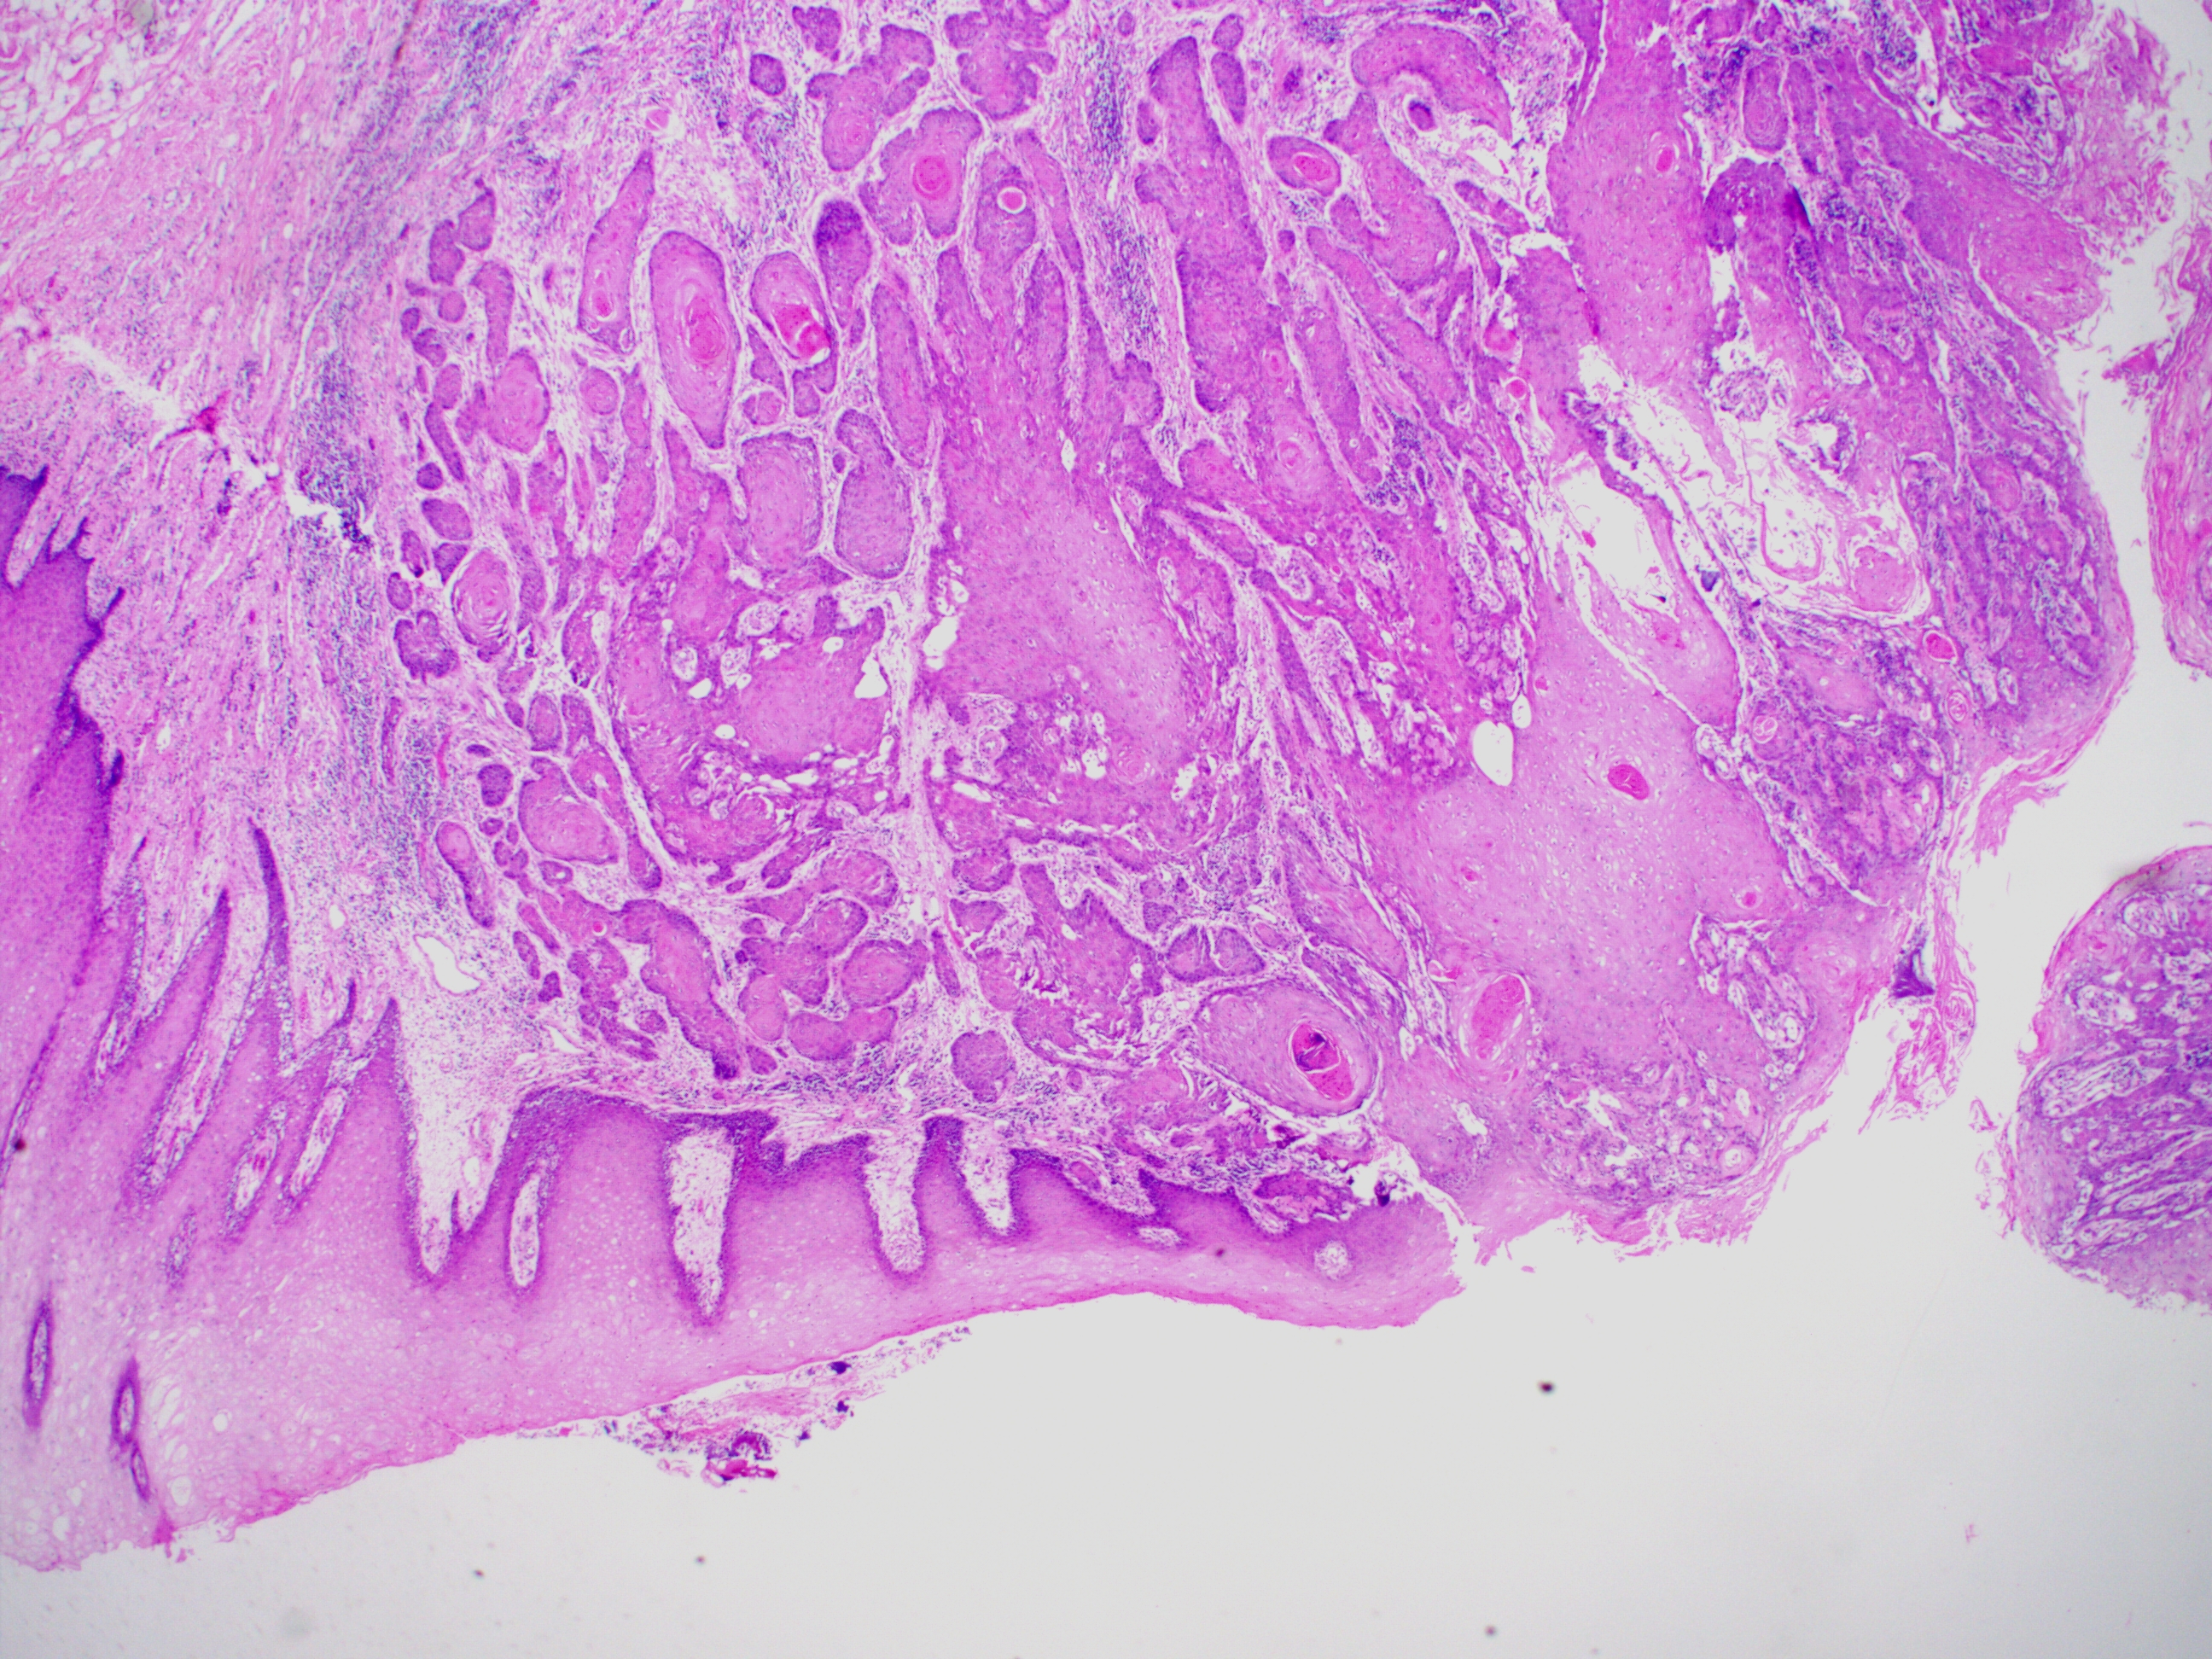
View 1: ×20.
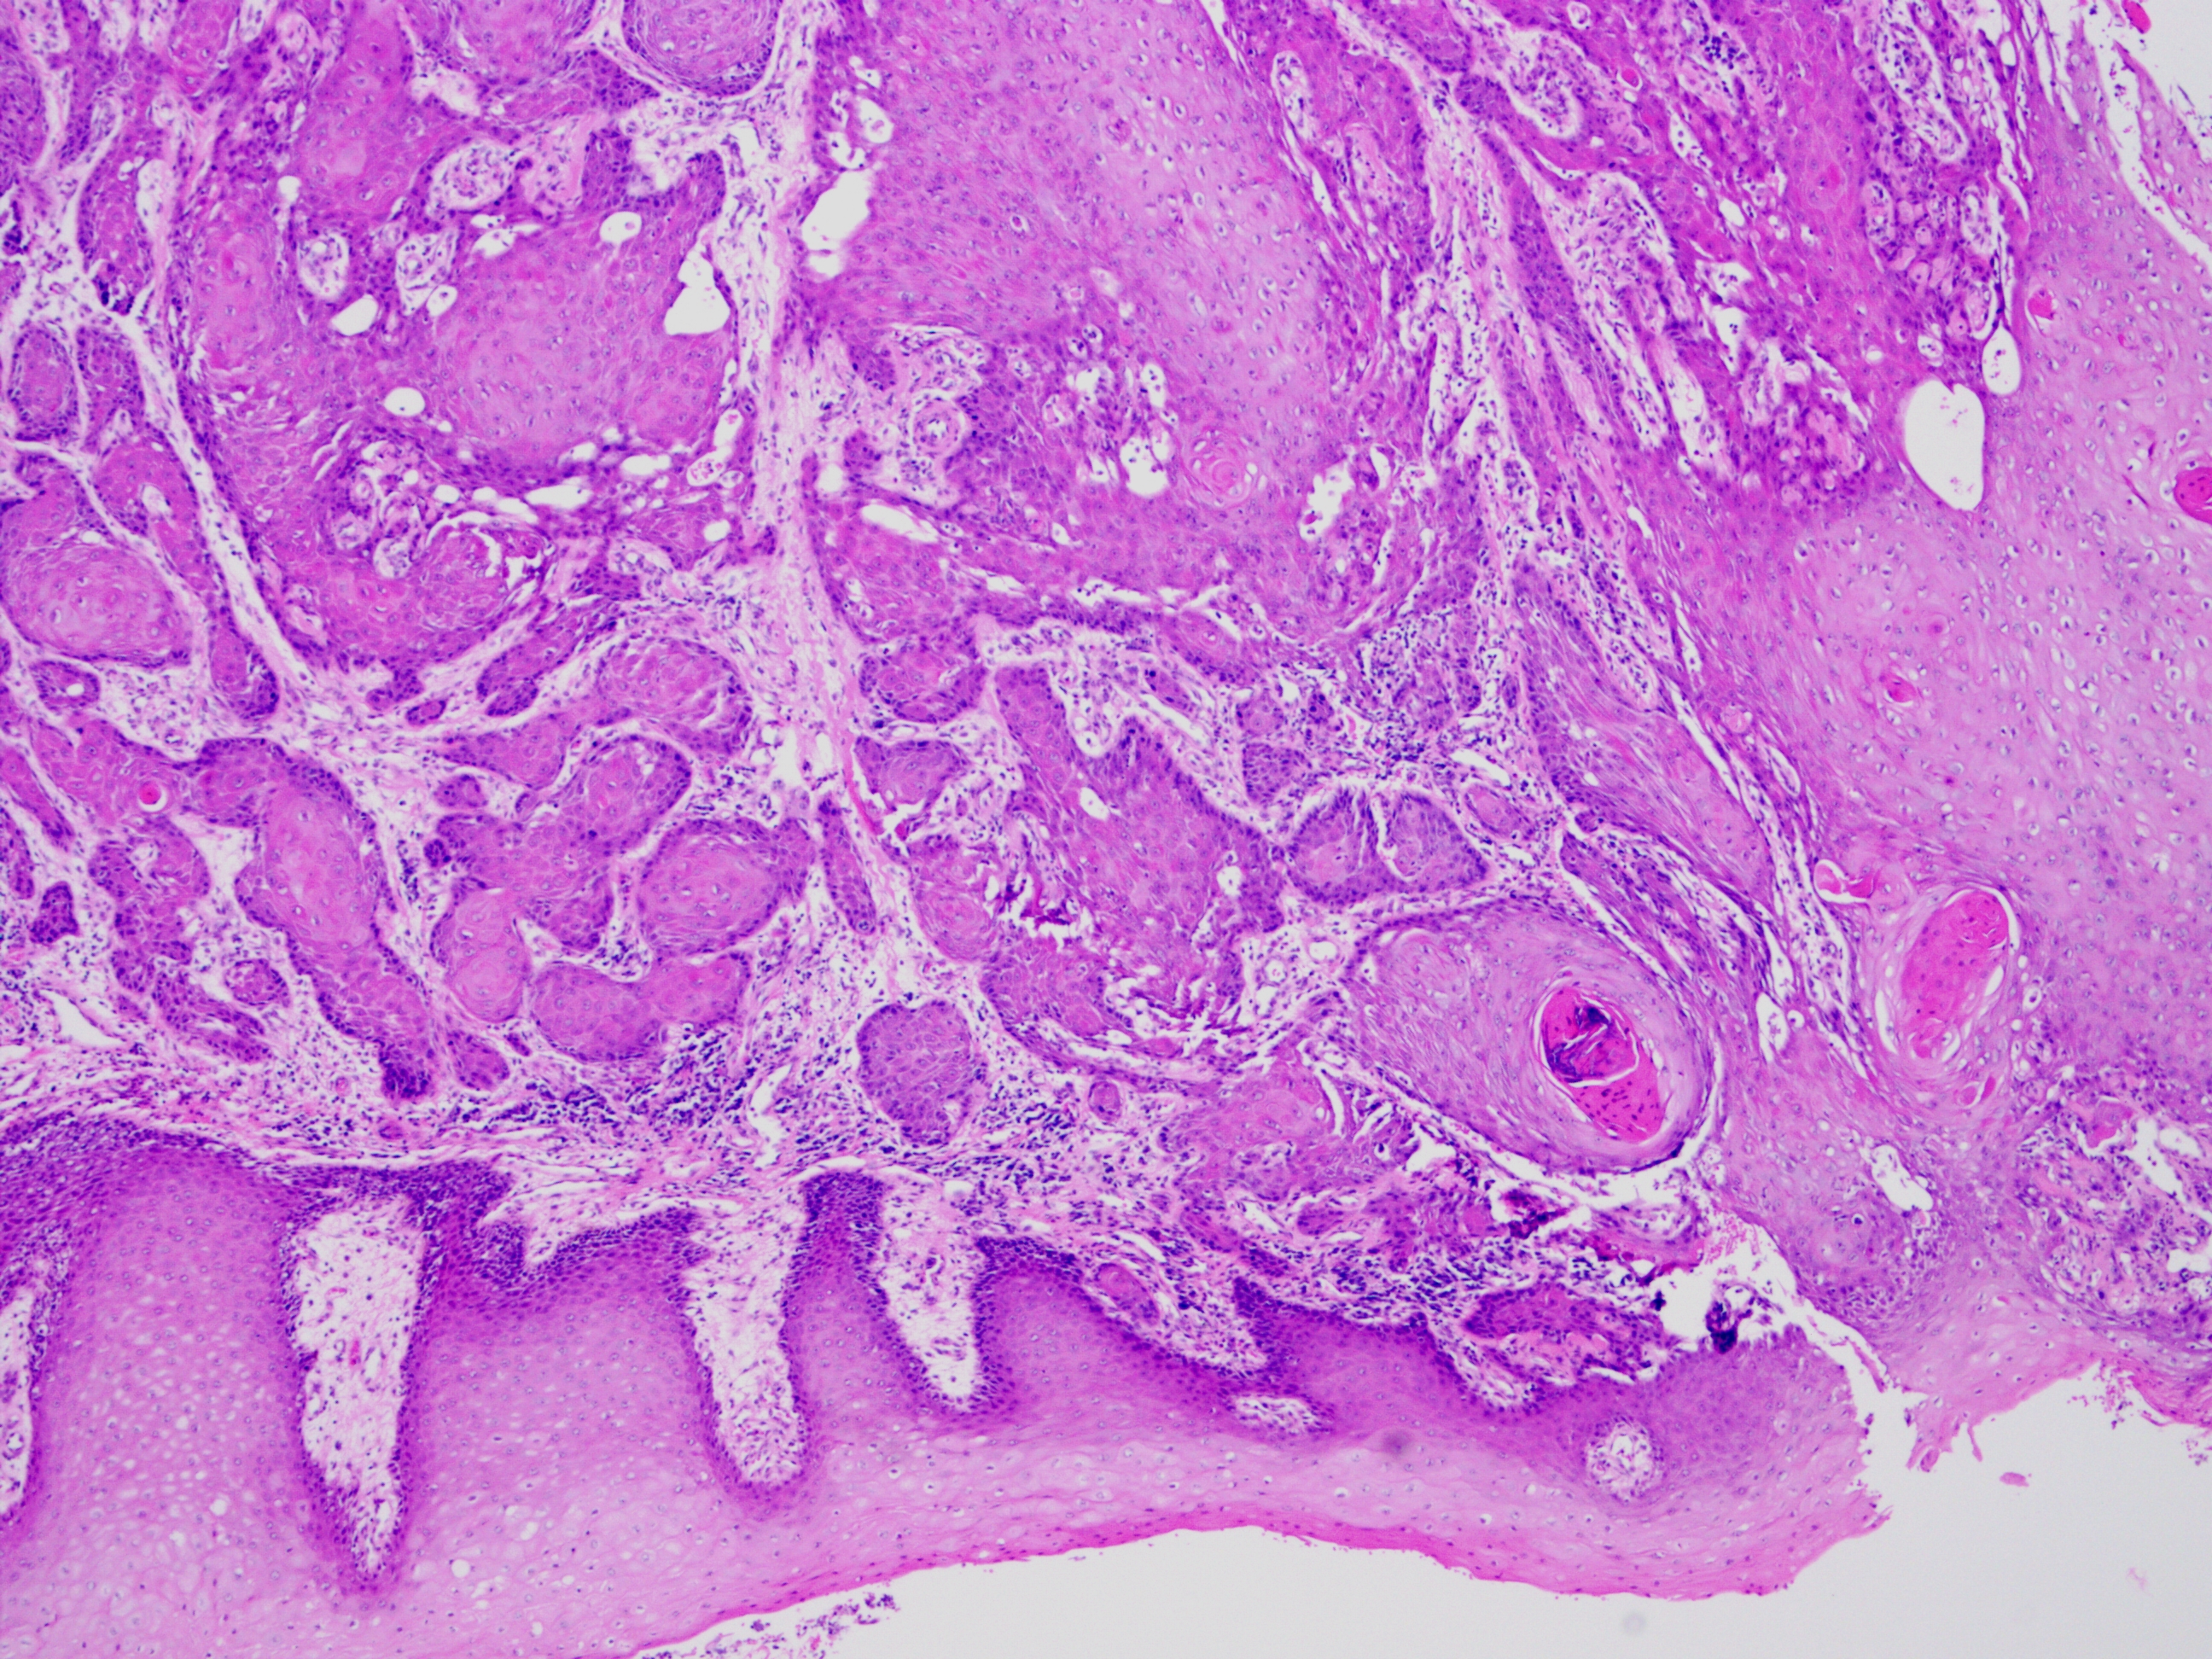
View 2: ×40.
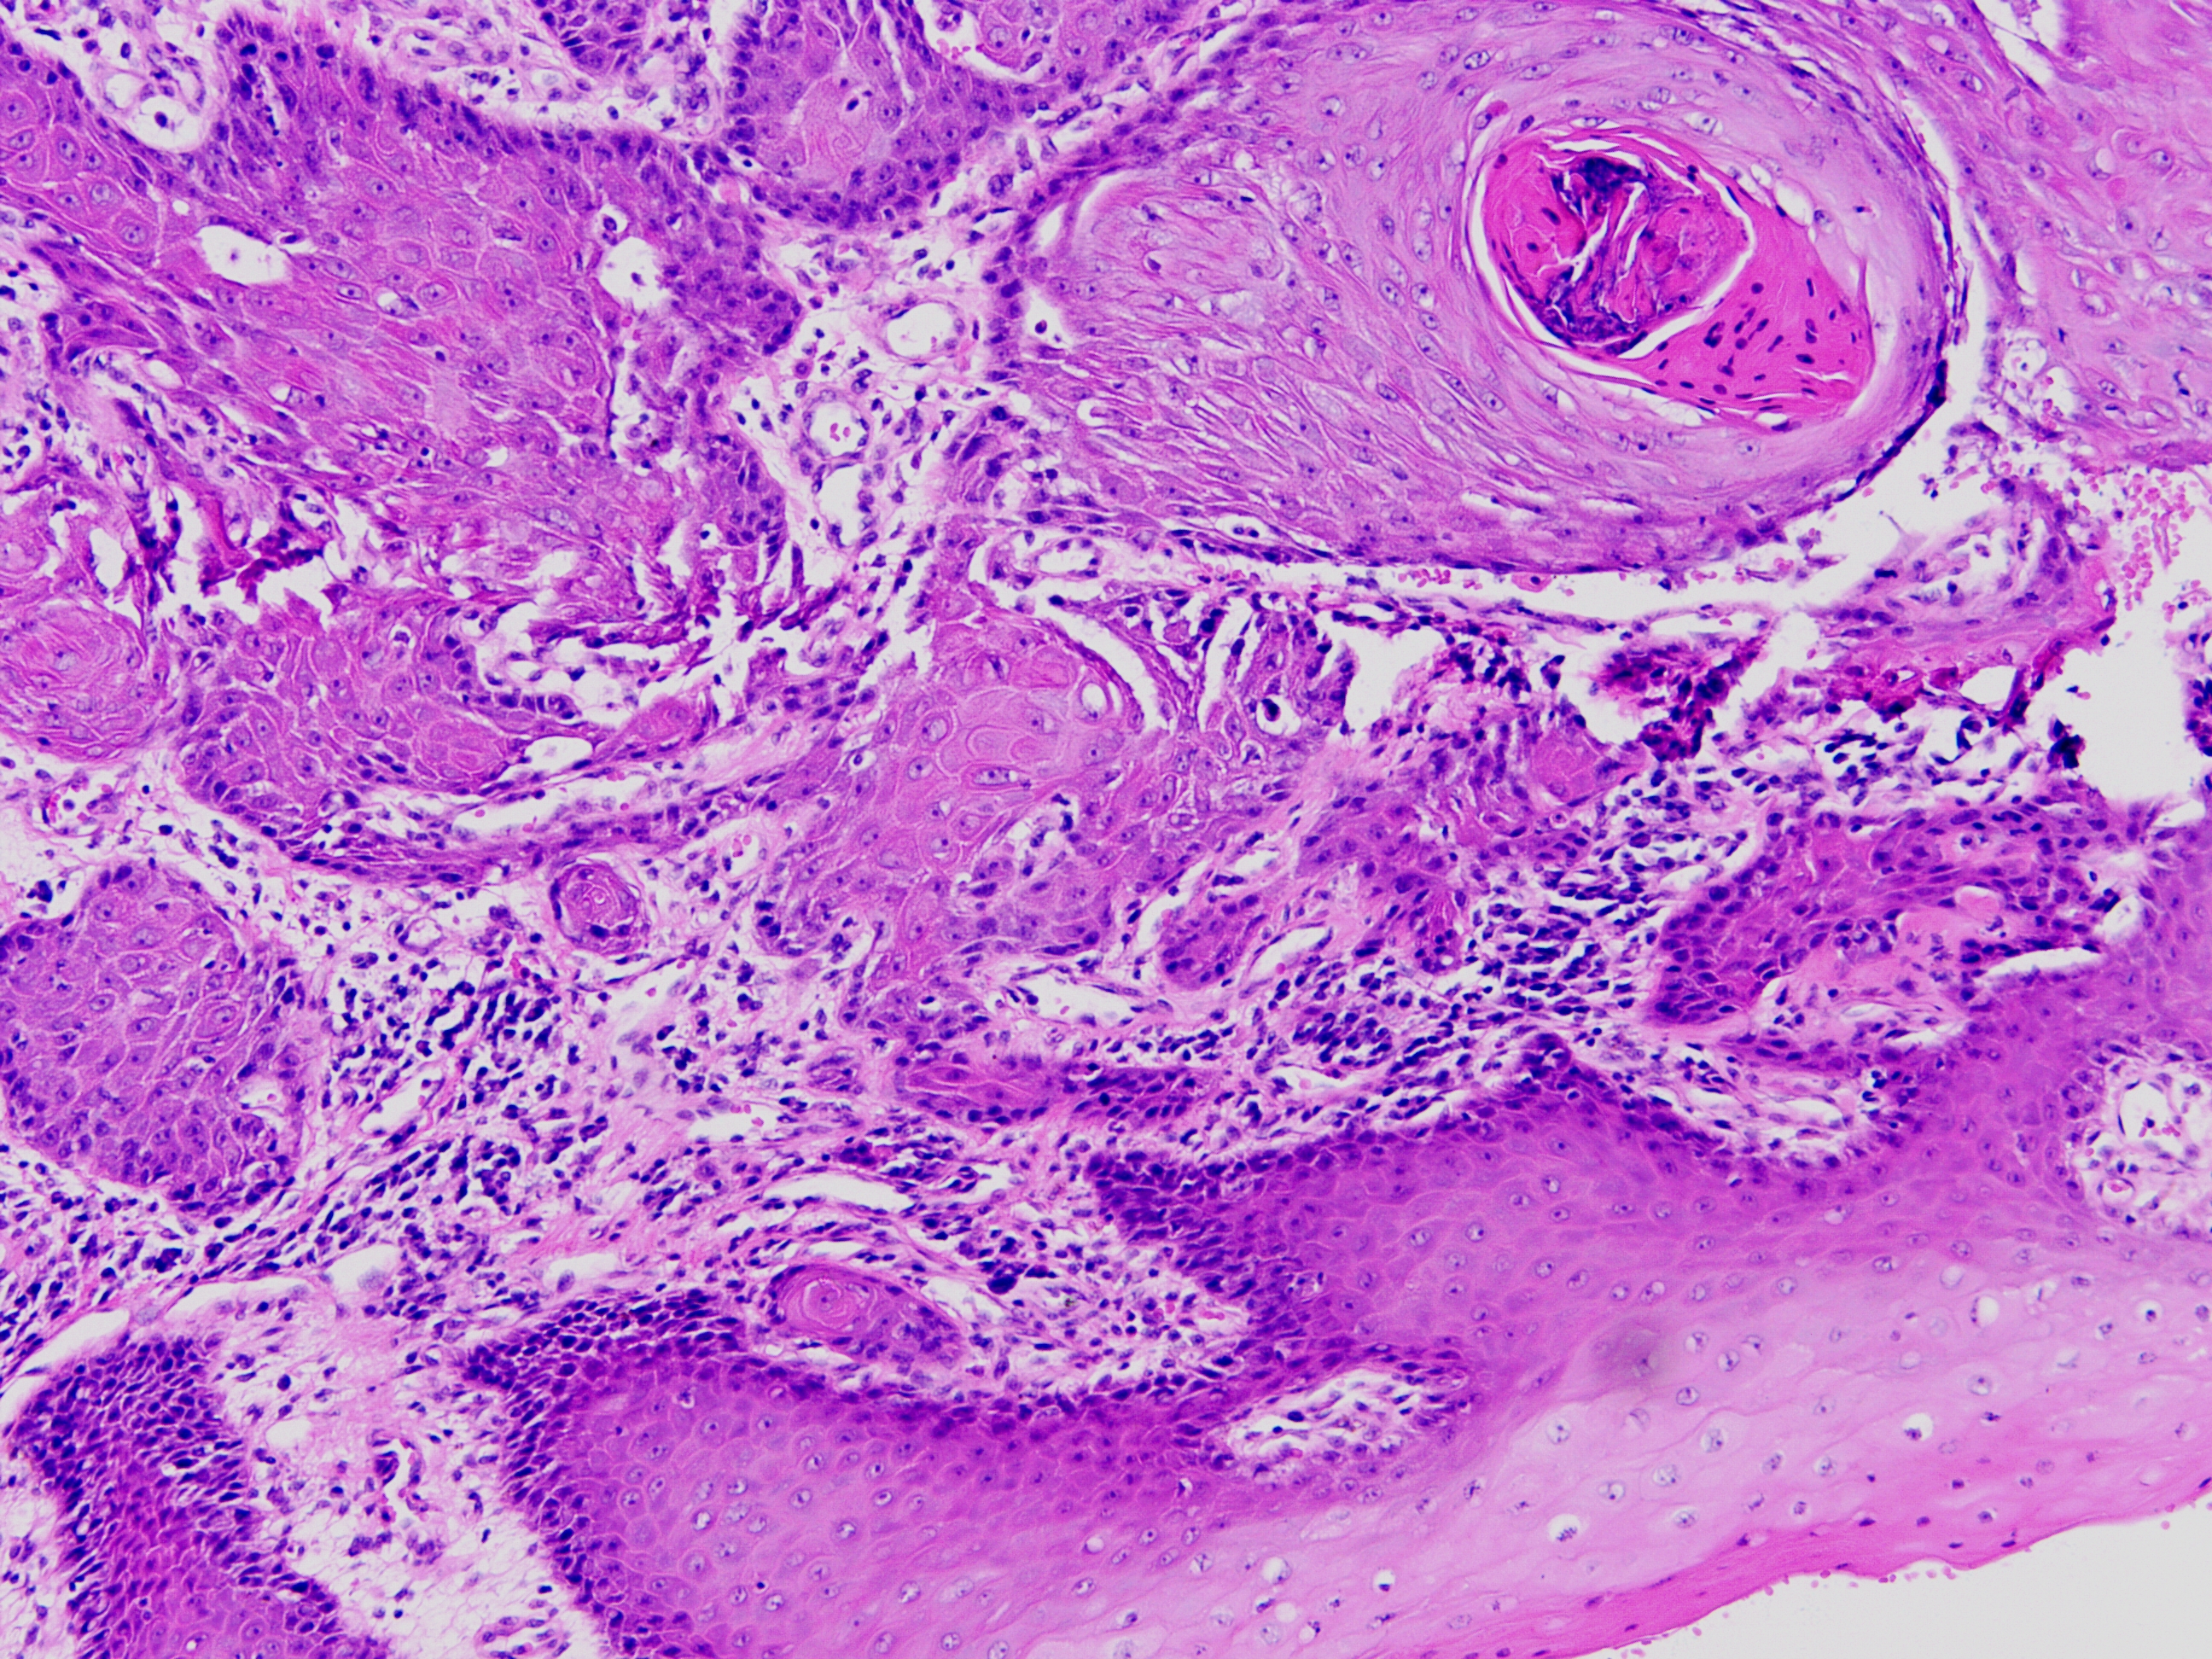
View 3: ×100.
Three views of one area: a lesion removed from the oropharynx or palate, stained with H&E, showing the tumor.
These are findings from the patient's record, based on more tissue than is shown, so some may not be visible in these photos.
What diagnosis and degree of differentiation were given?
Well differentiated squamous cell carcinoma.
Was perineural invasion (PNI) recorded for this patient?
No.
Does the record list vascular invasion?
No.
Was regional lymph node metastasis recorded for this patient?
No.
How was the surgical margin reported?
Negative.